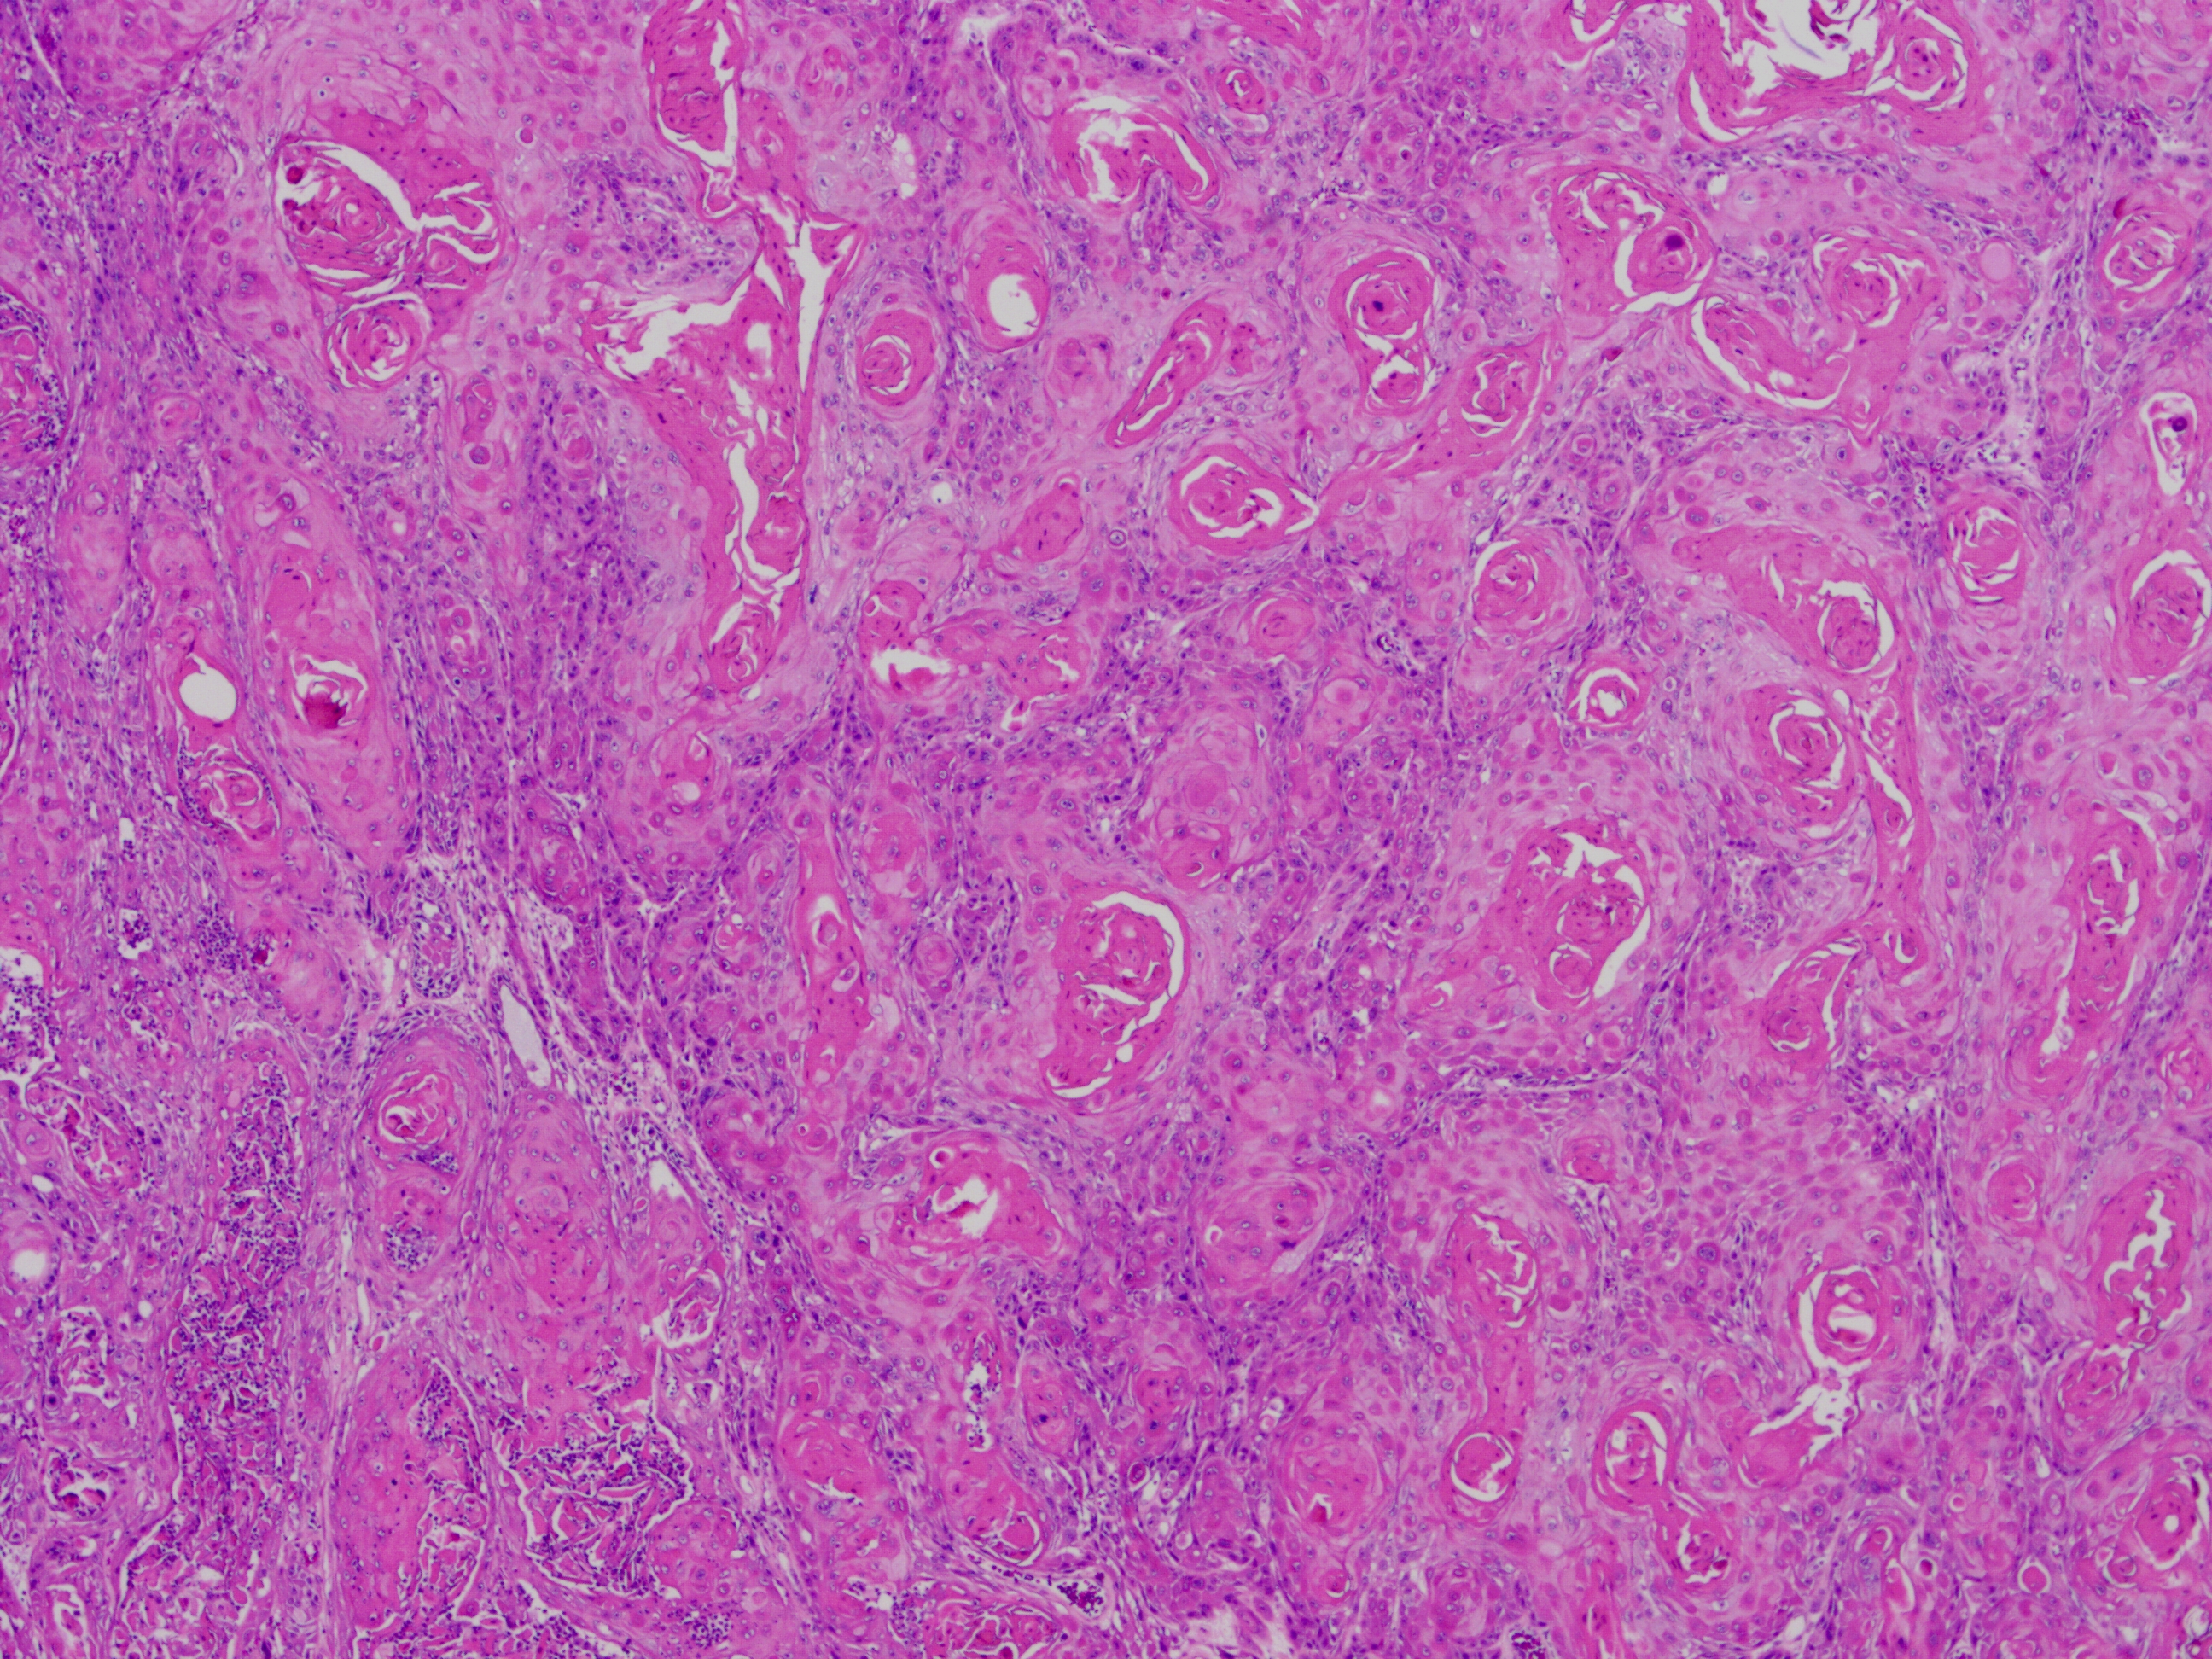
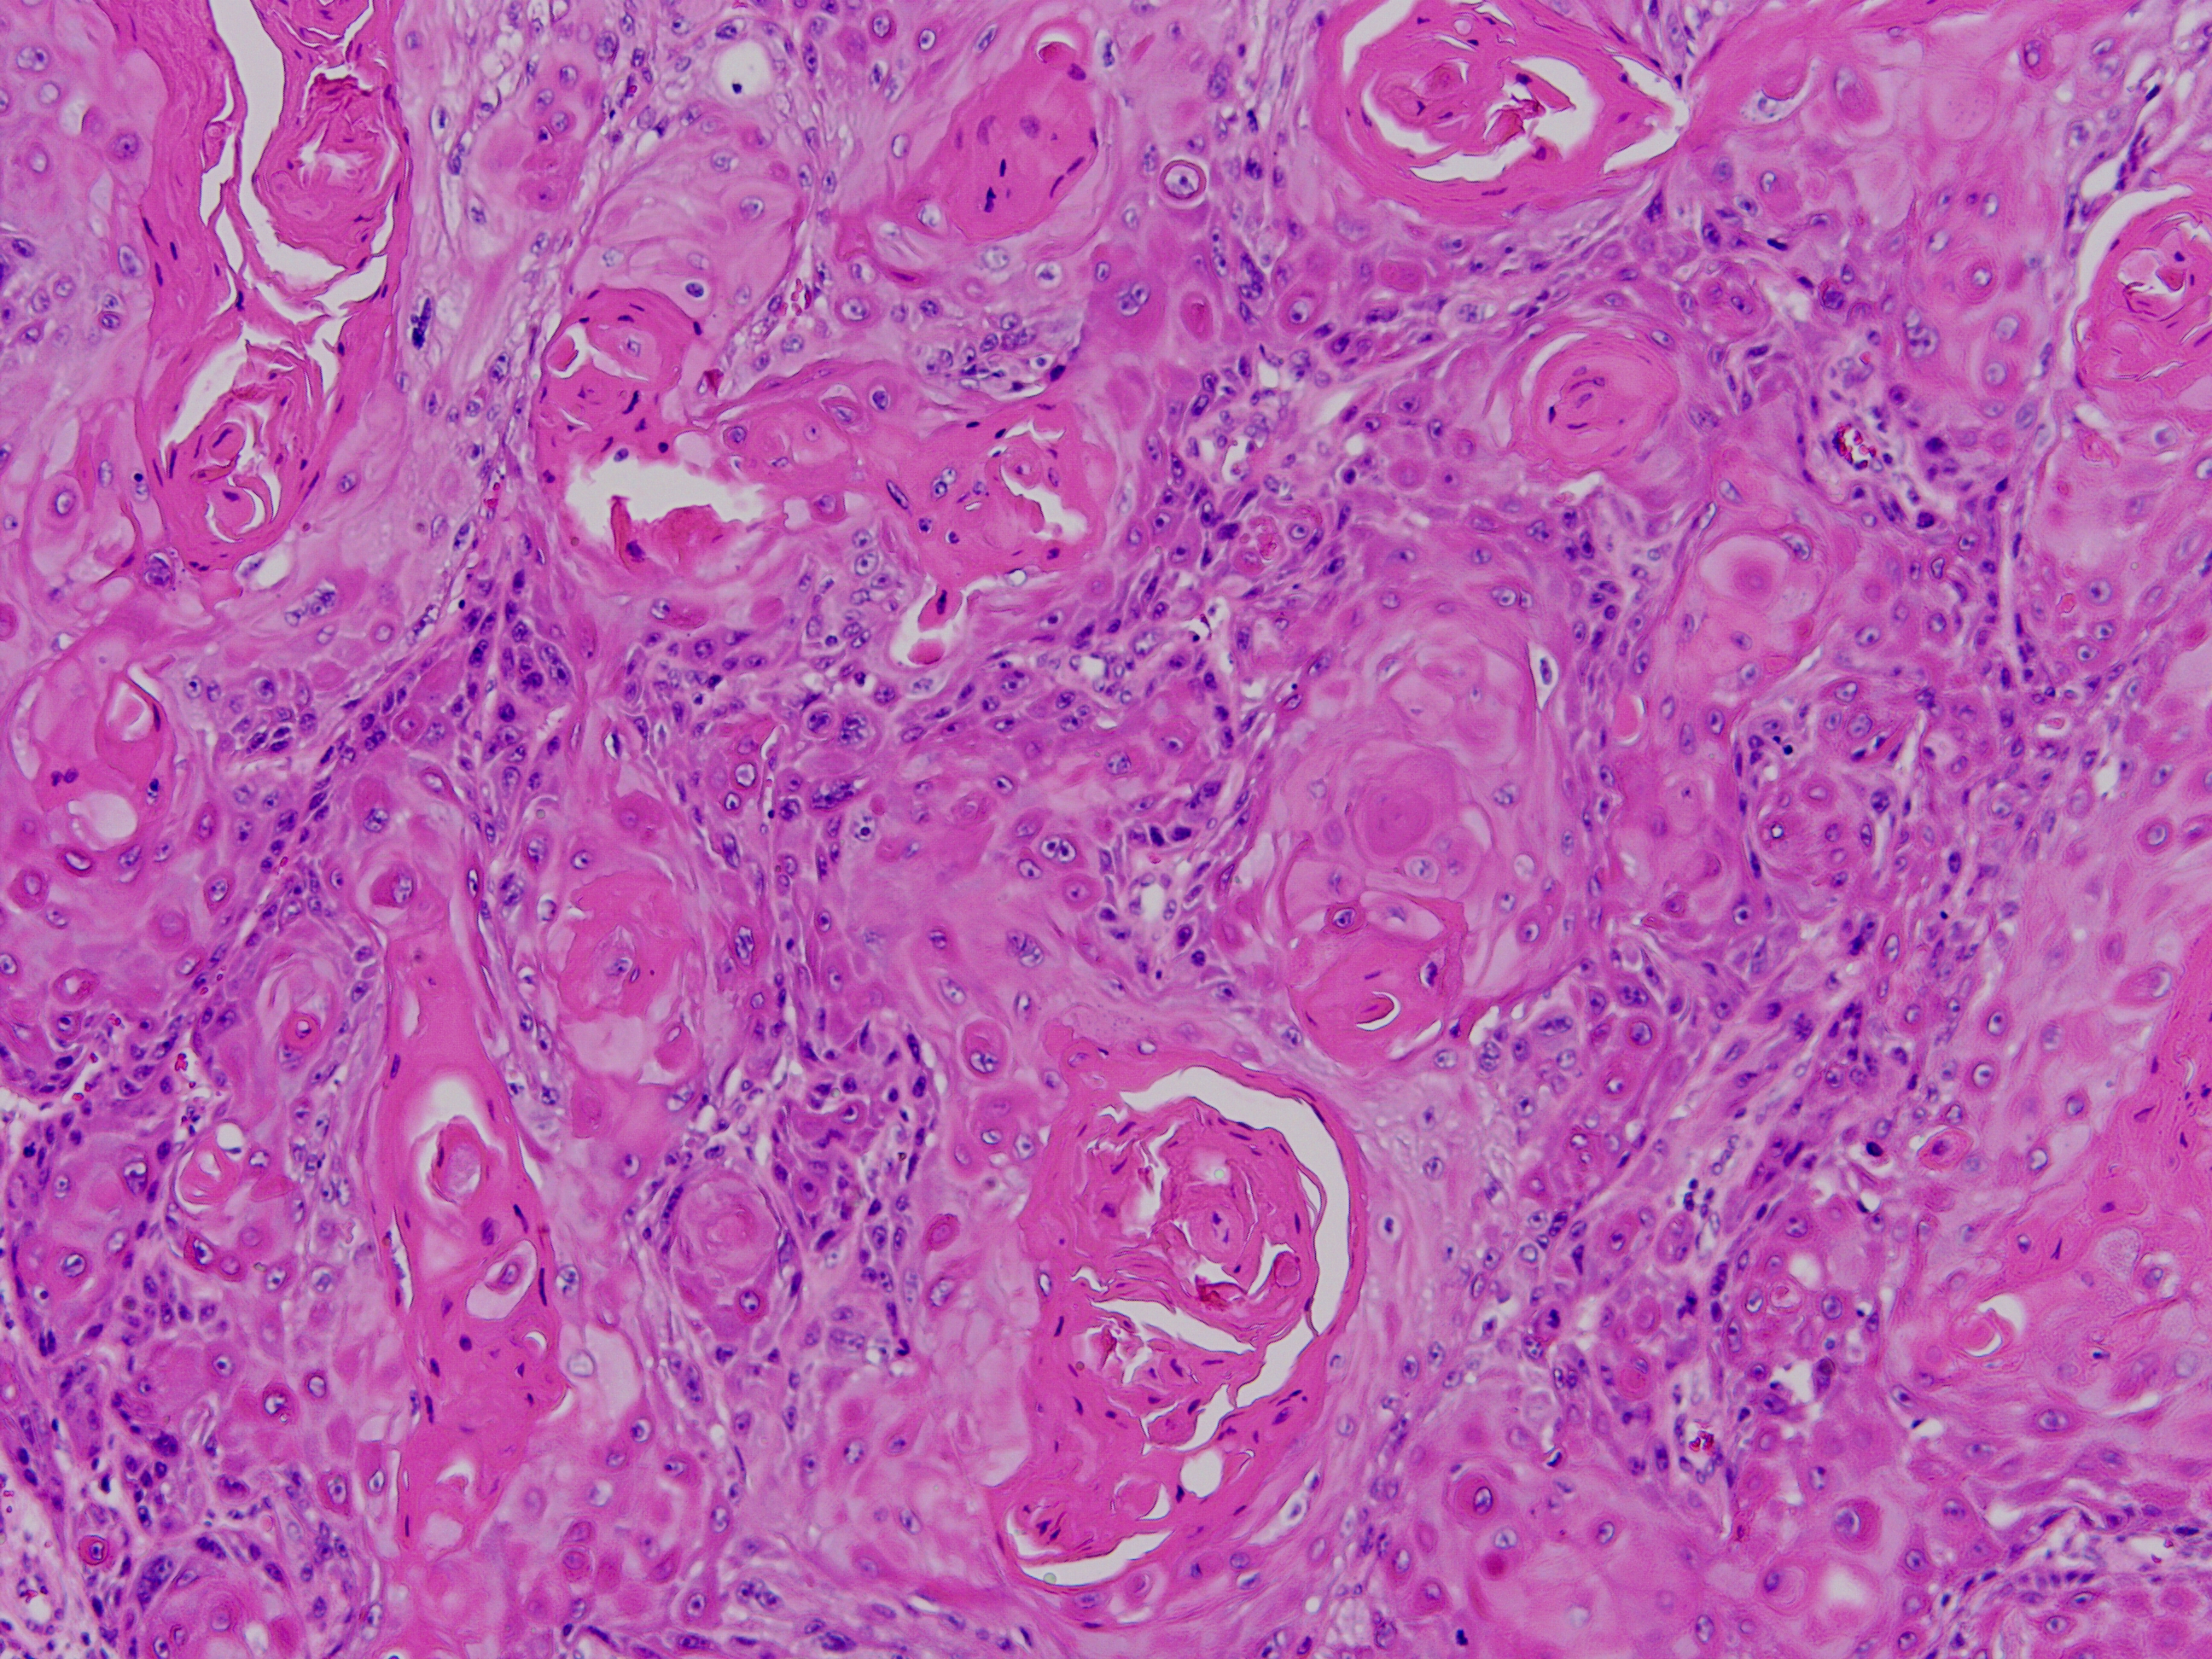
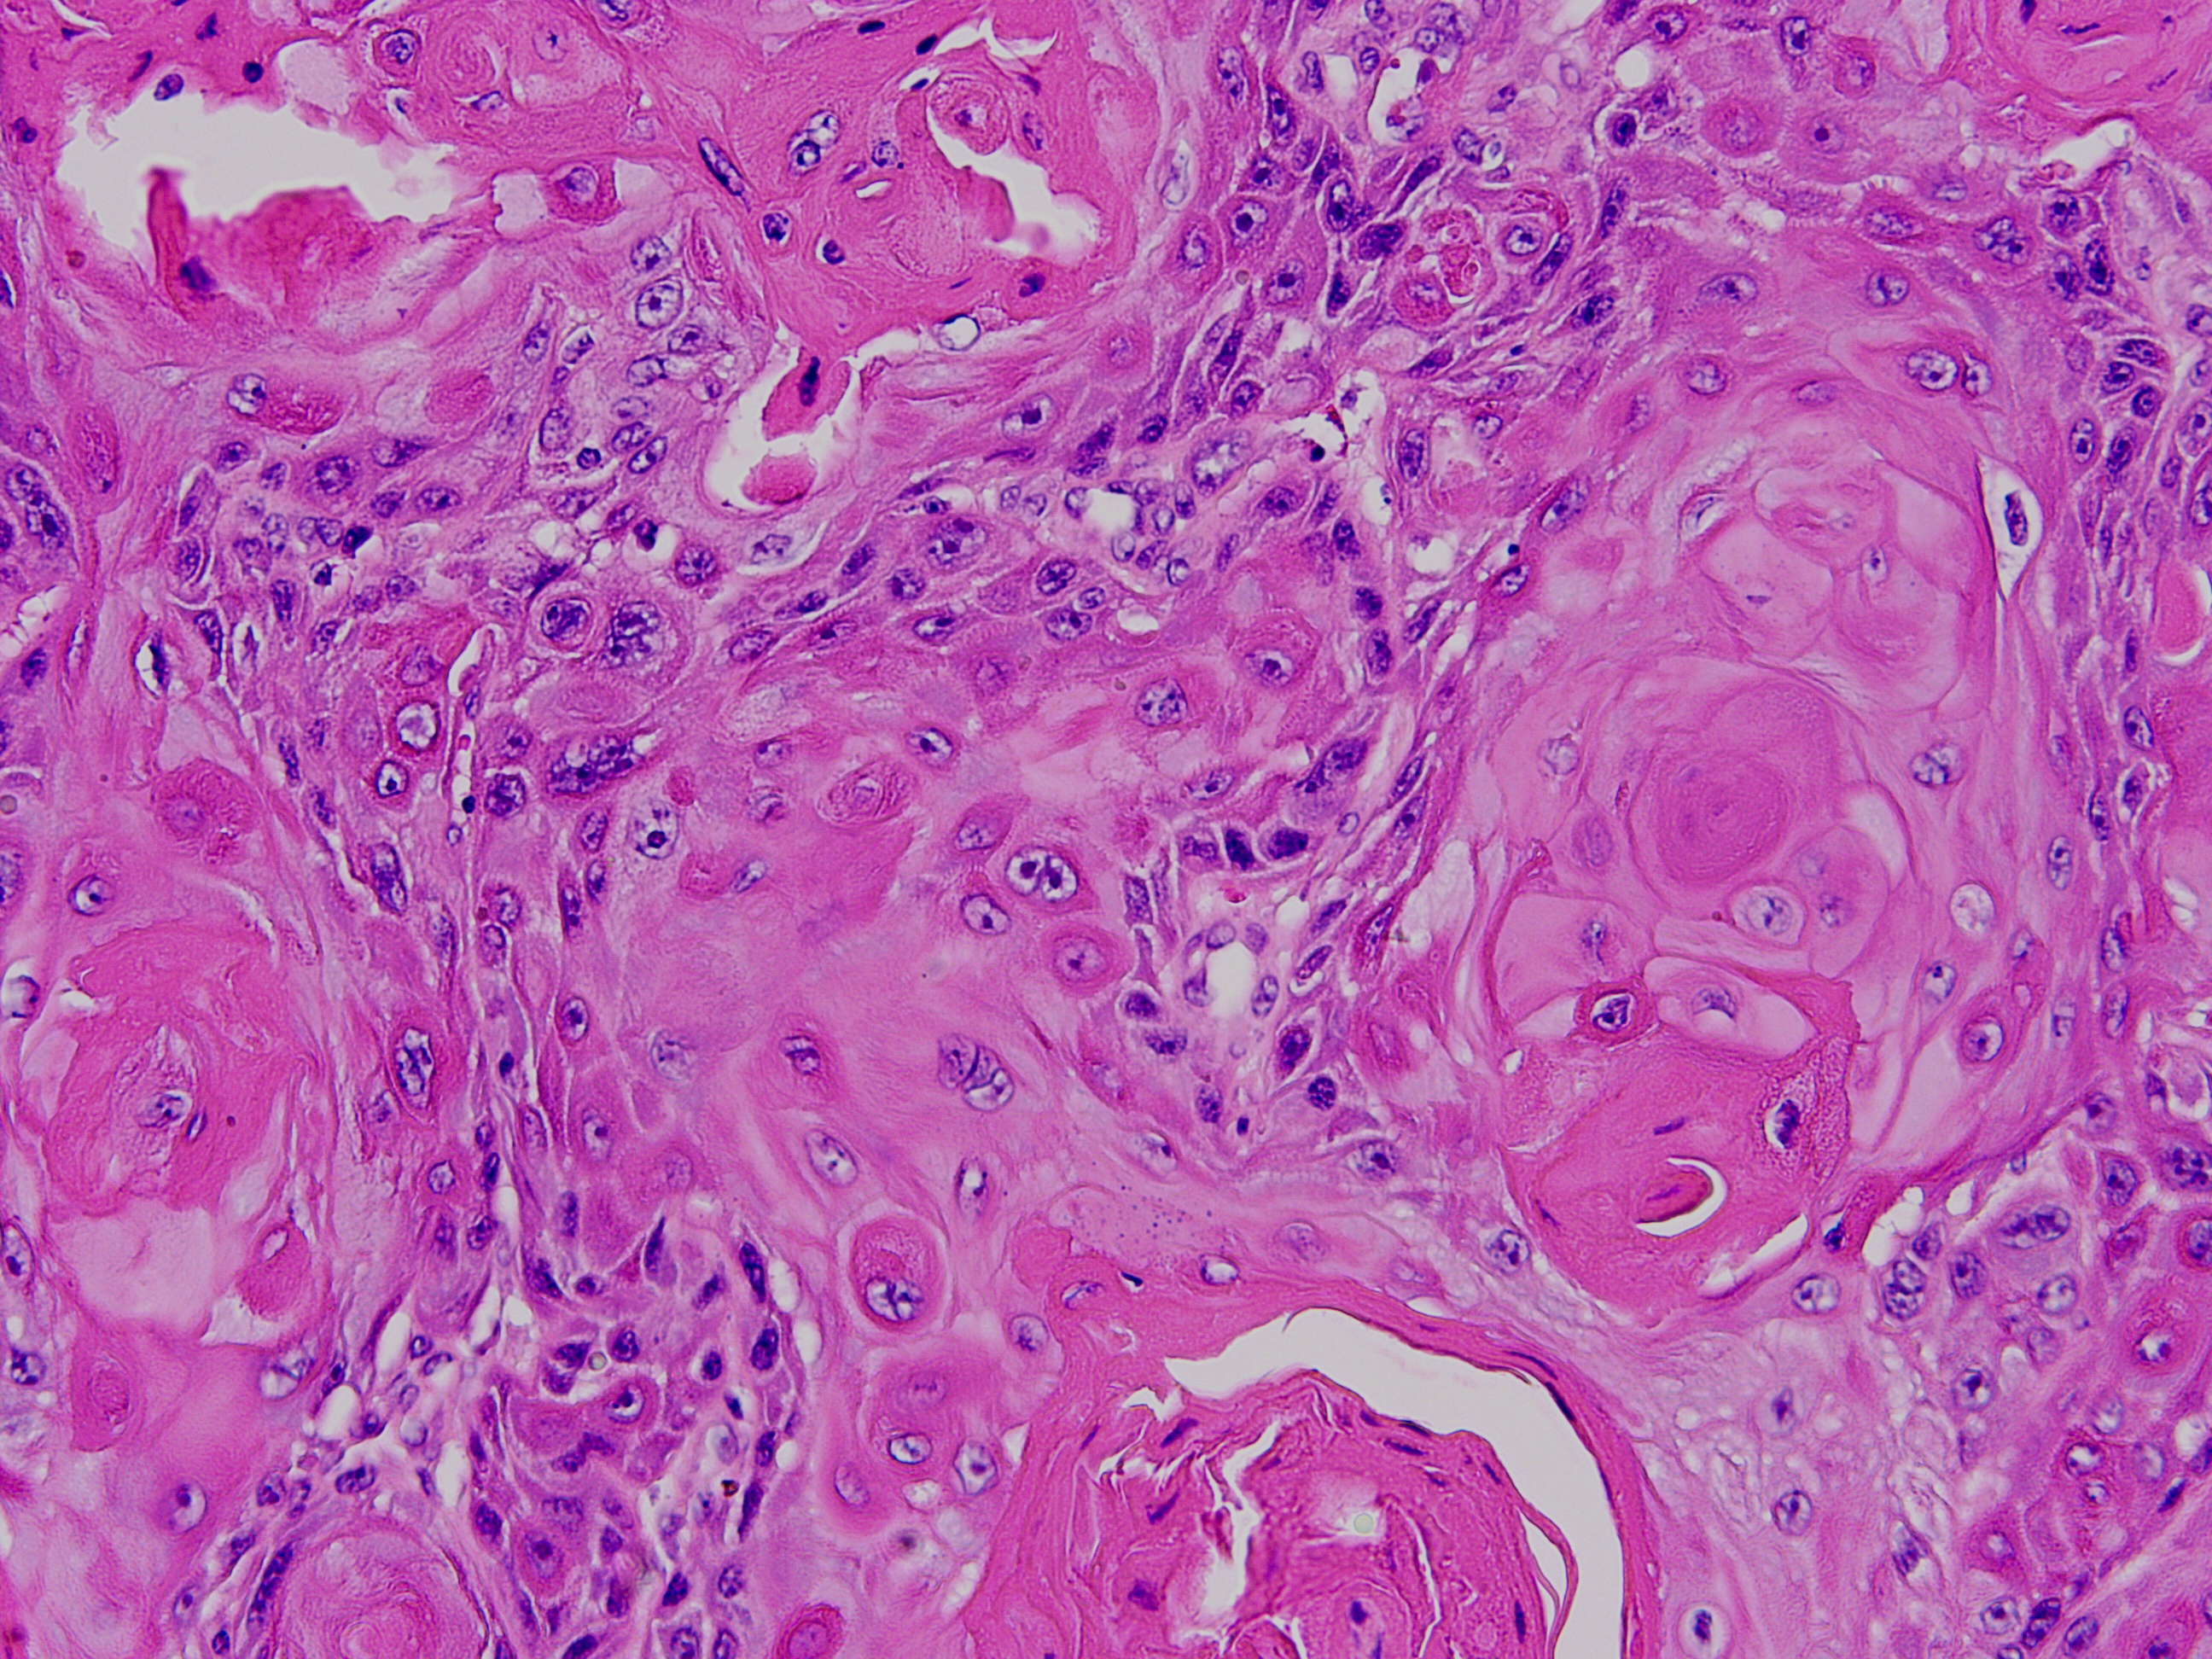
Light microscopy, hematoxylin and eosin stain, tissue from the gingiva or jaw. In view is the core of the tumor at ×40, ×100 and ×200, in that order.
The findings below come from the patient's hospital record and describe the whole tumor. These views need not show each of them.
Diagnosis: squamous cell carcinoma
Tumor differentiation: moderately differentiated
Perineural invasion: not recorded
Vascular invasion: not recorded
Regional lymph node metastasis: recorded
Resection margin: clear of tumor